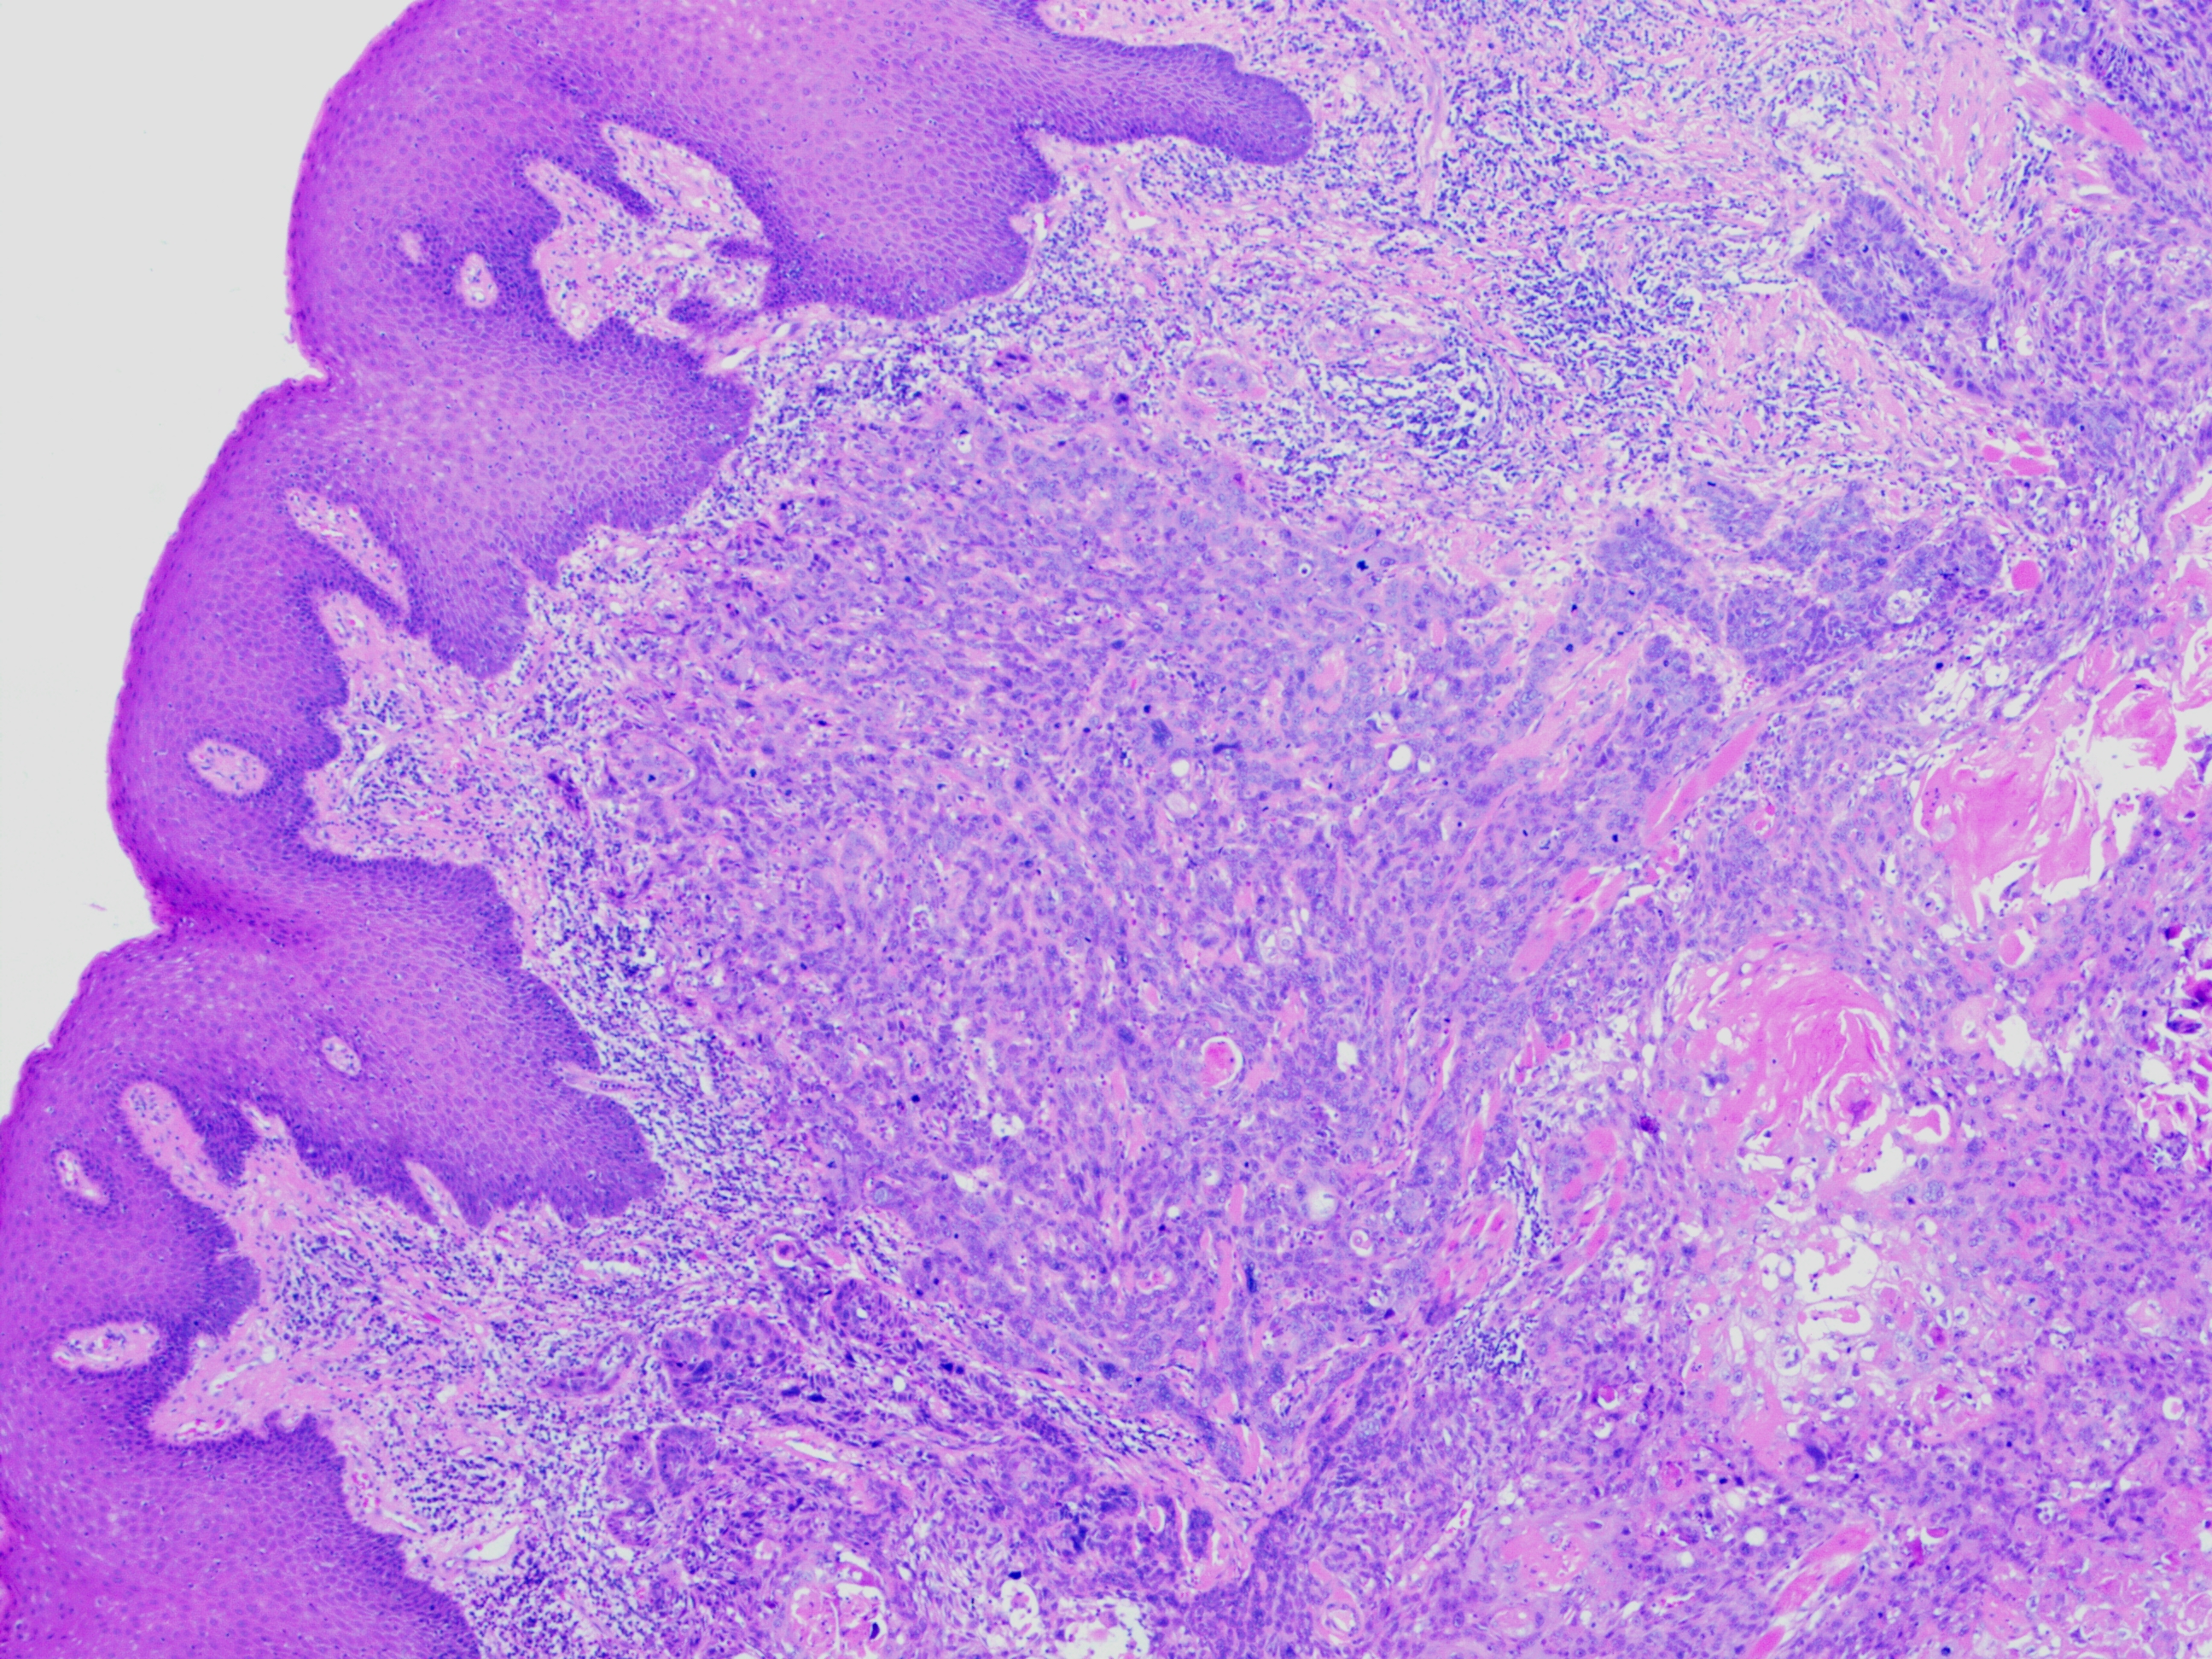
(H&E, original magnification x40)
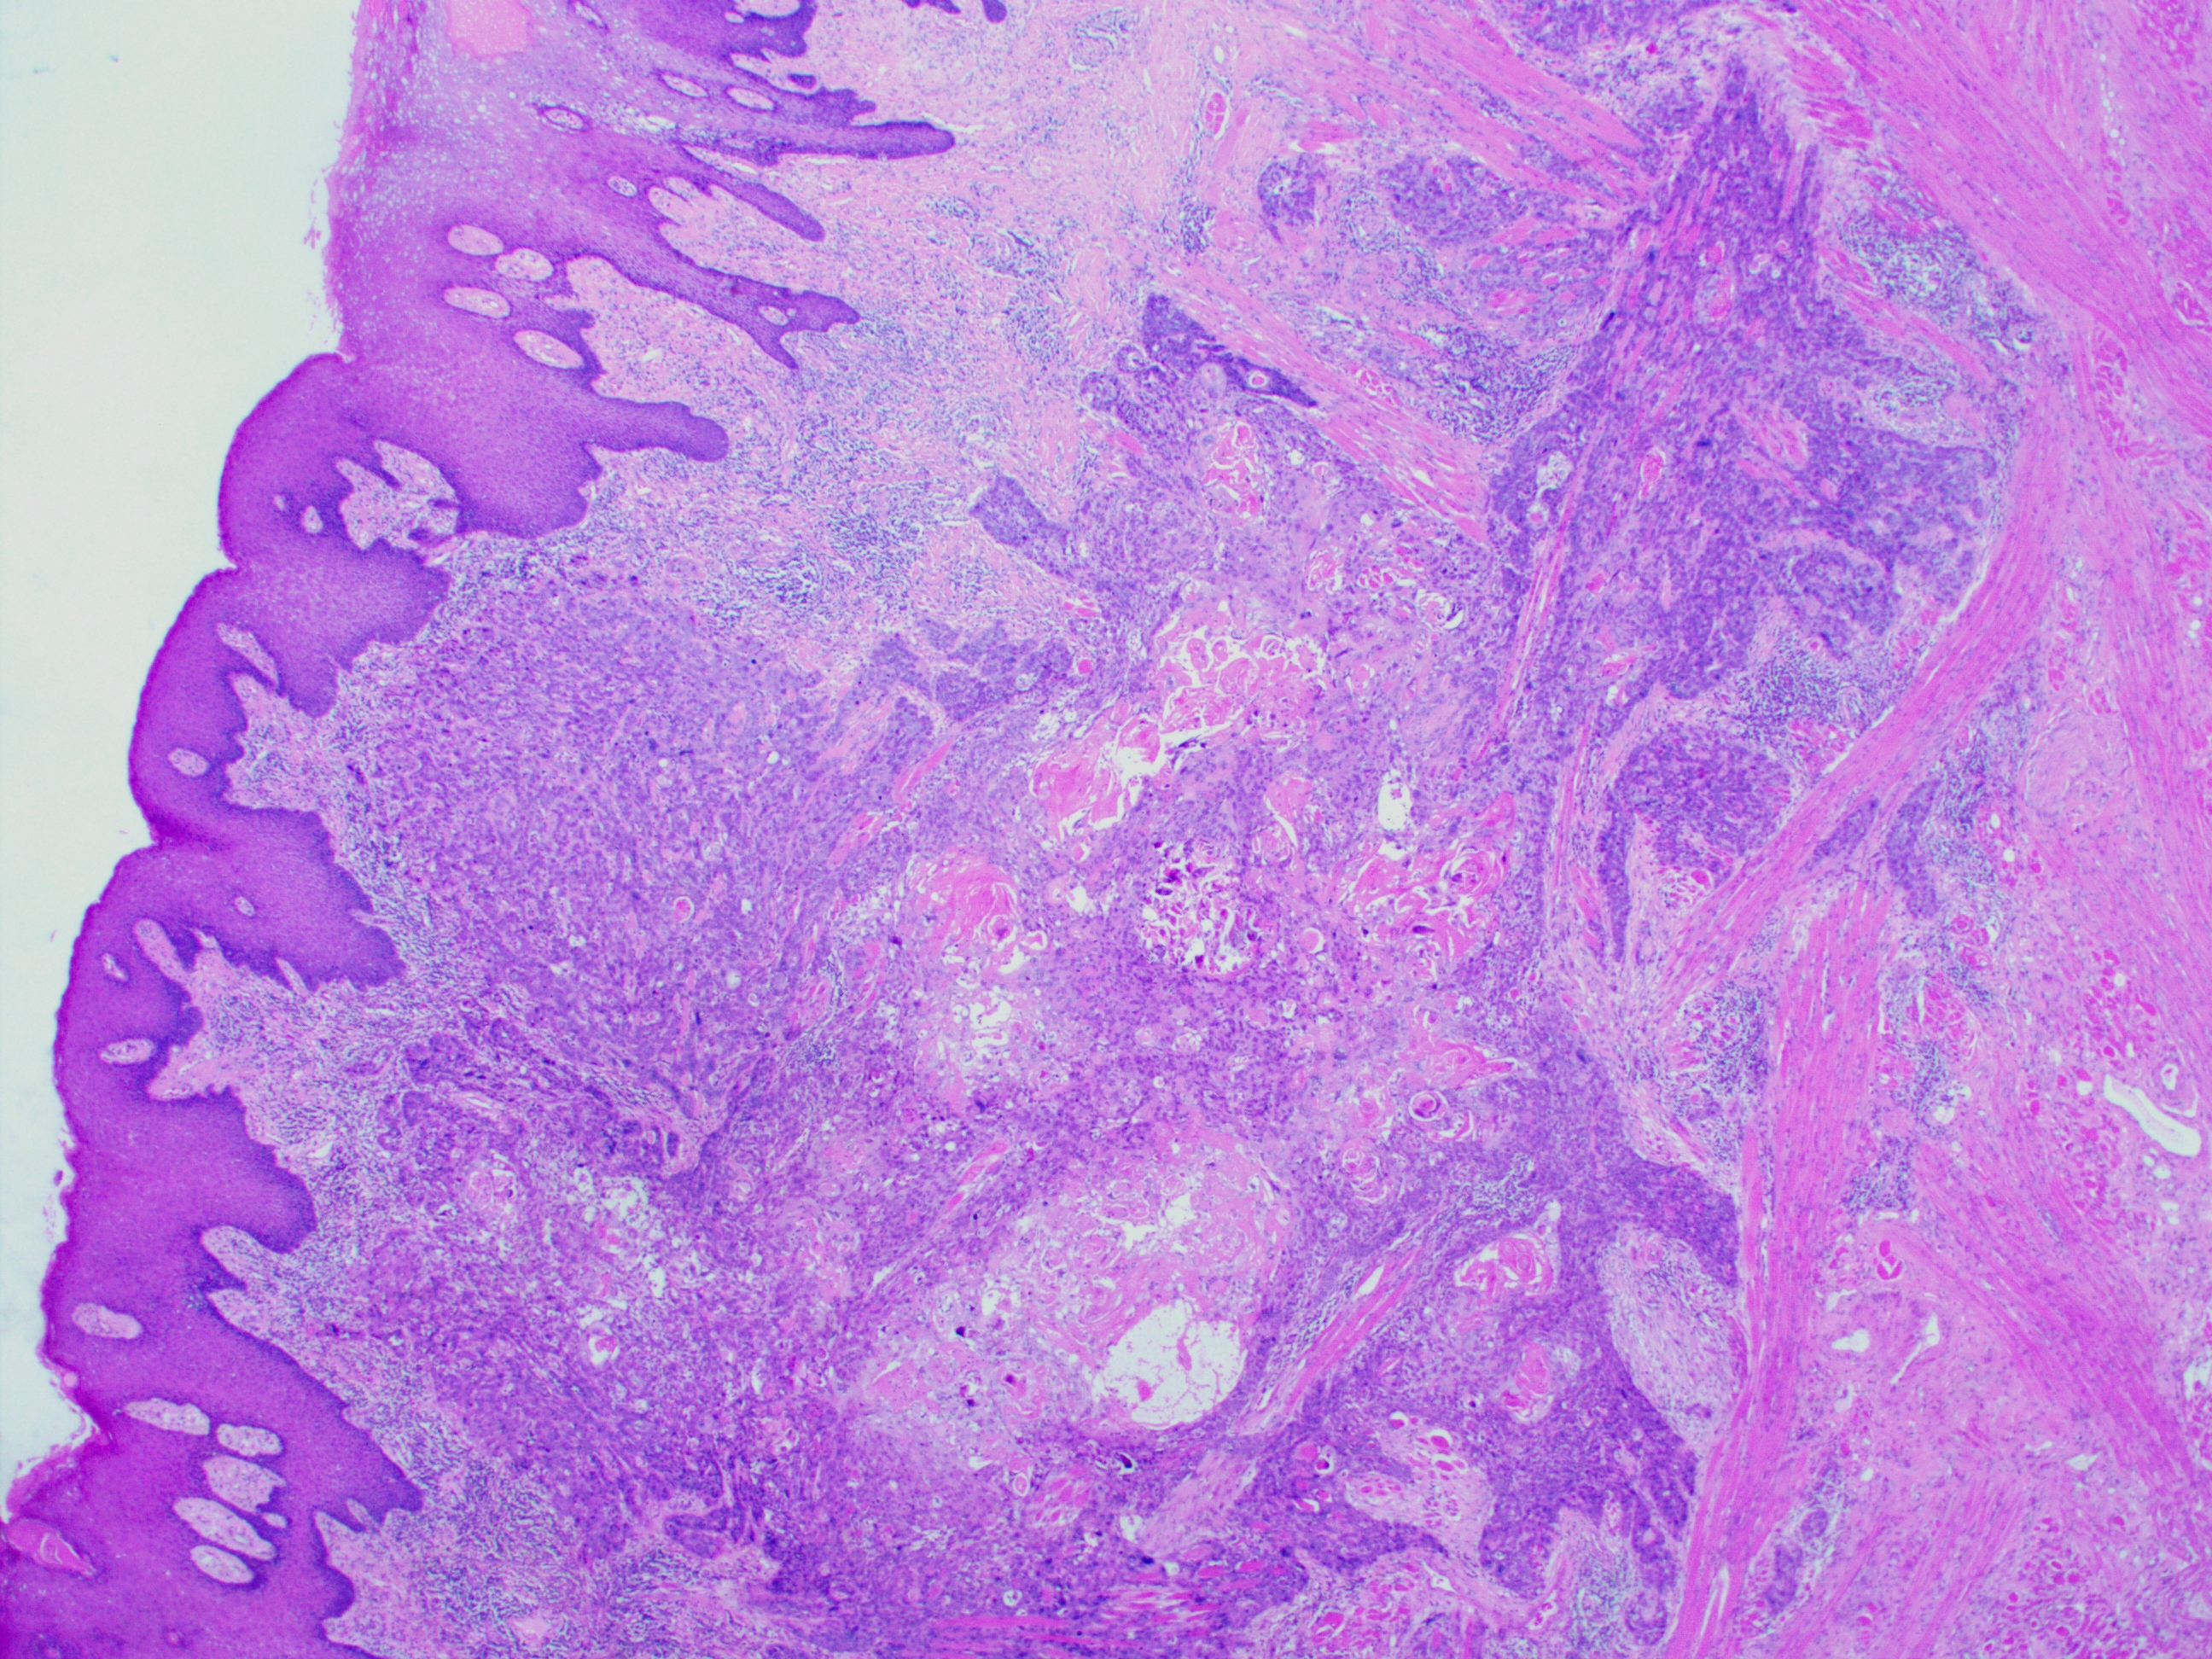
(H&E, original magnification x20)
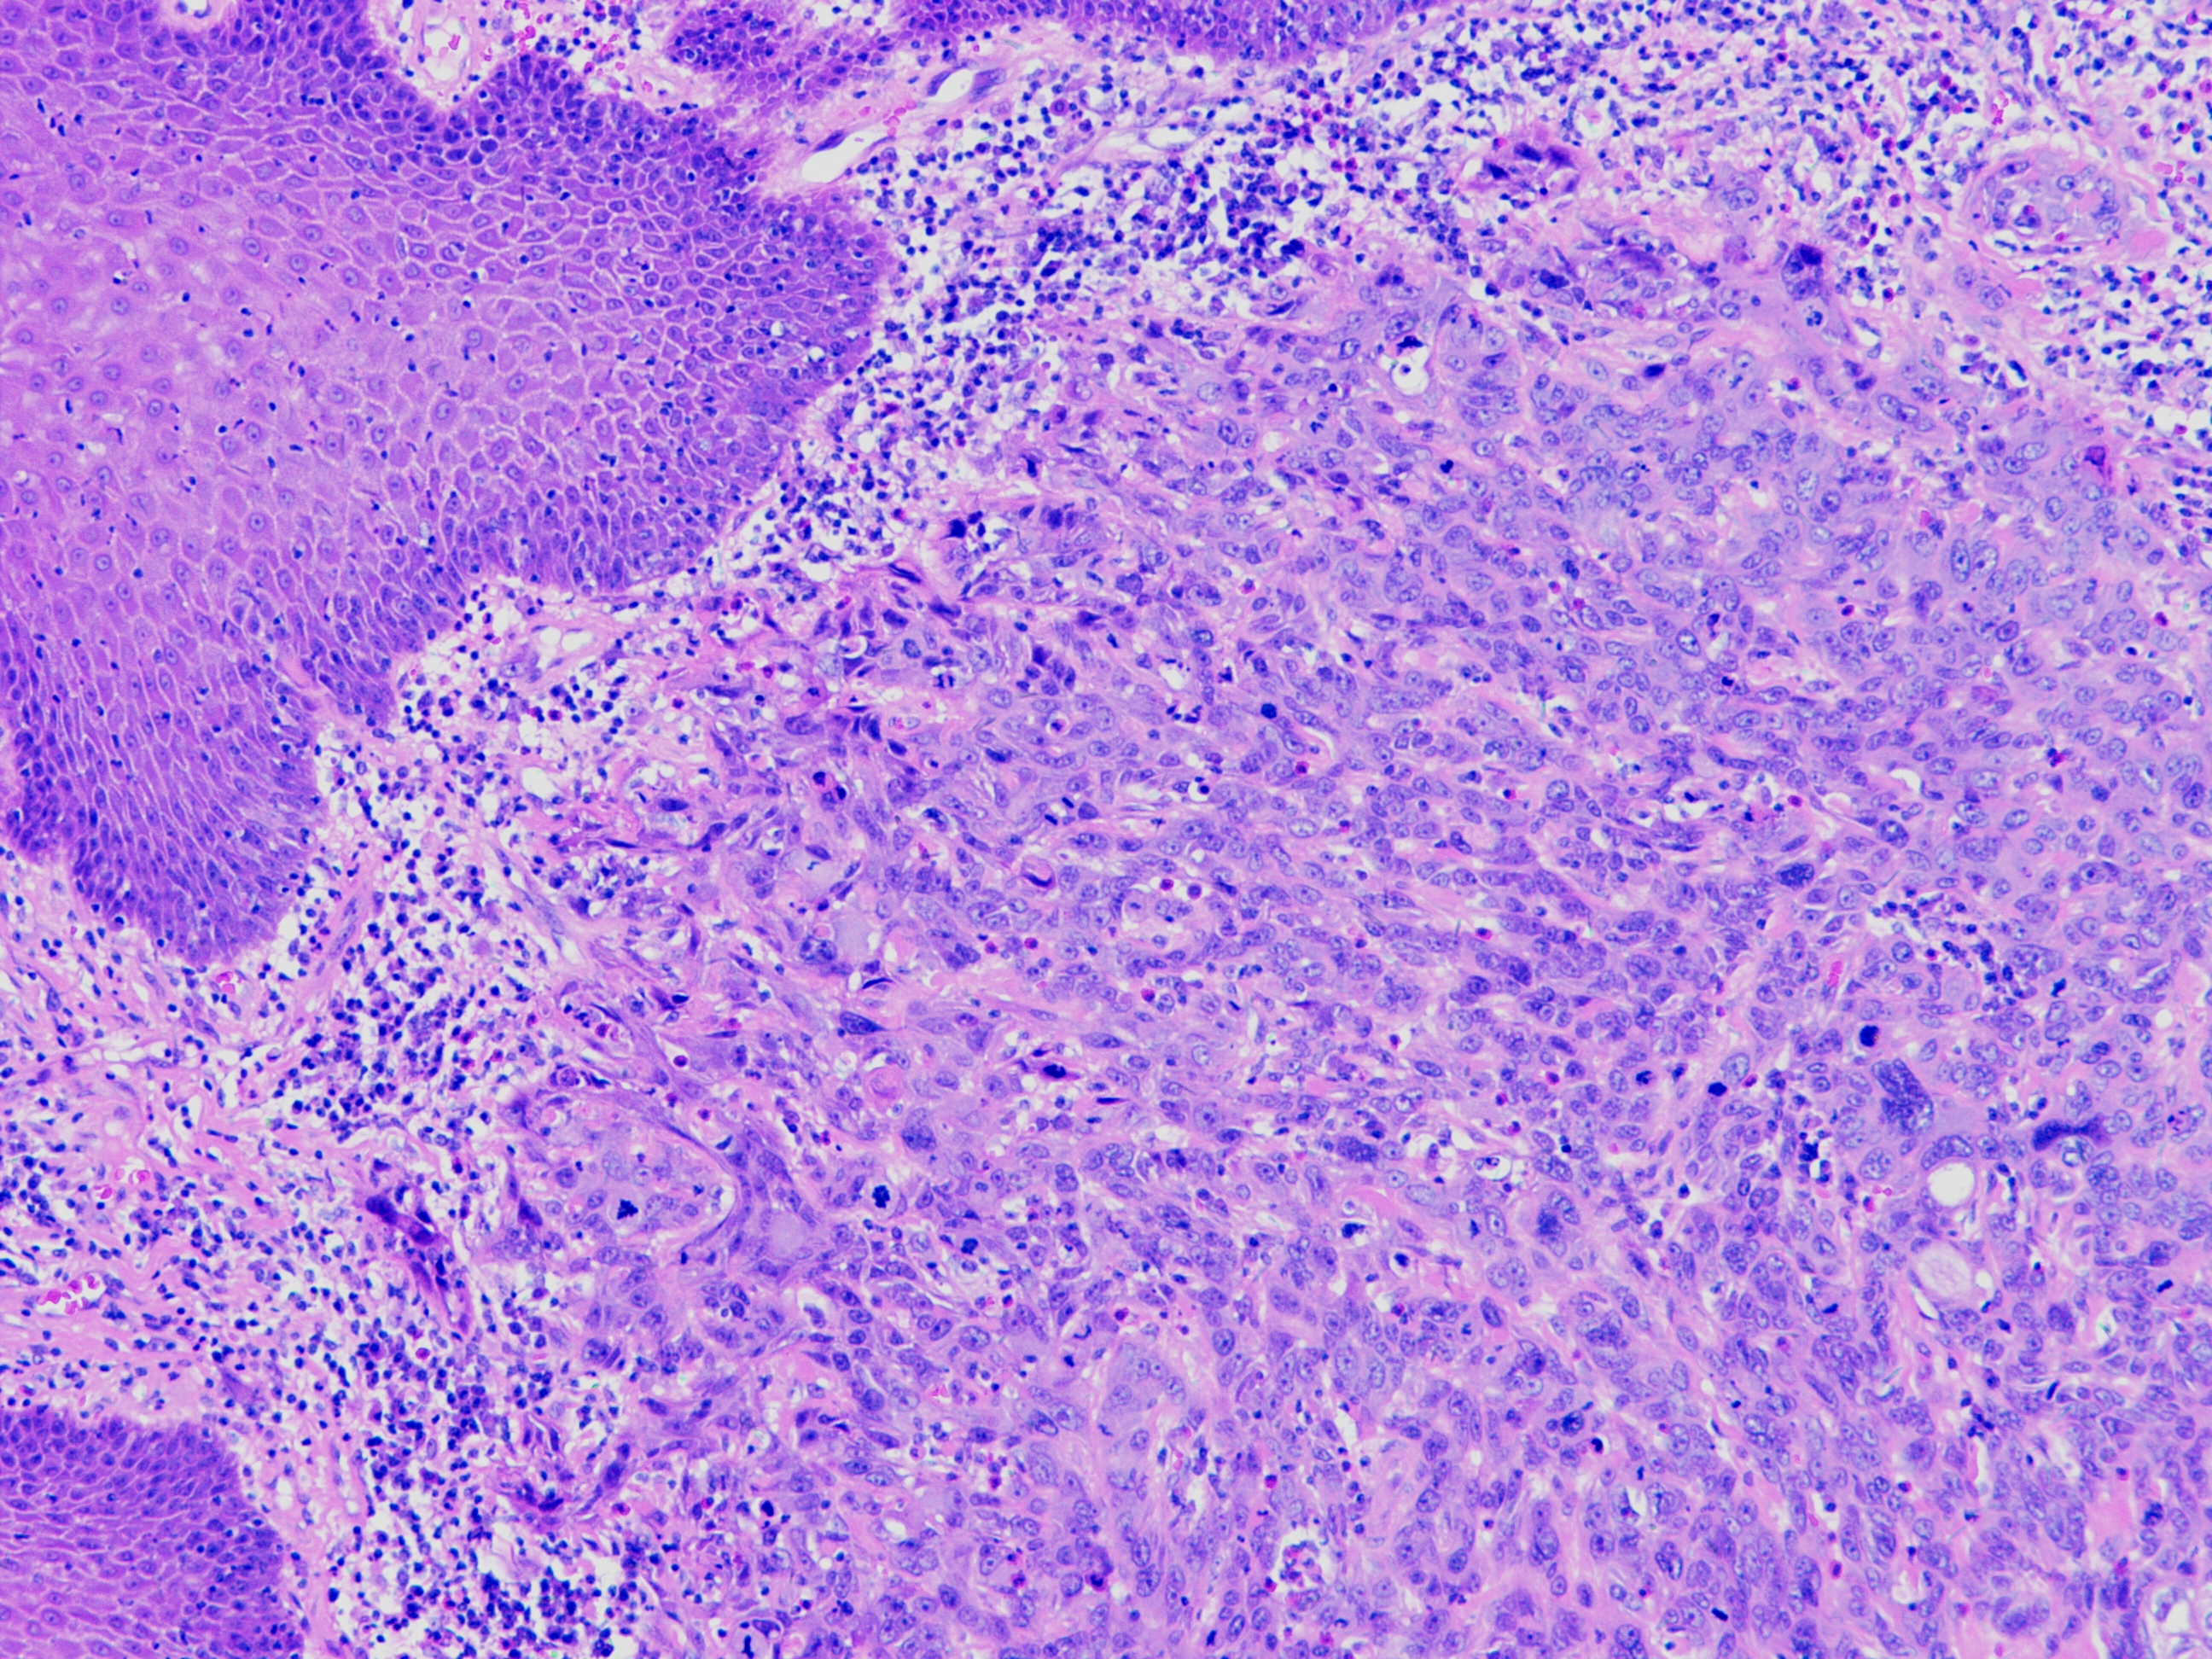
(H&E, original magnification x100)
Three microscope photos: a lesion removed from the tongue, stained with H&E, showing the tumor.
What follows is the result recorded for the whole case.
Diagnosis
Moderately differentiated squamous cell carcinoma of the tongue.